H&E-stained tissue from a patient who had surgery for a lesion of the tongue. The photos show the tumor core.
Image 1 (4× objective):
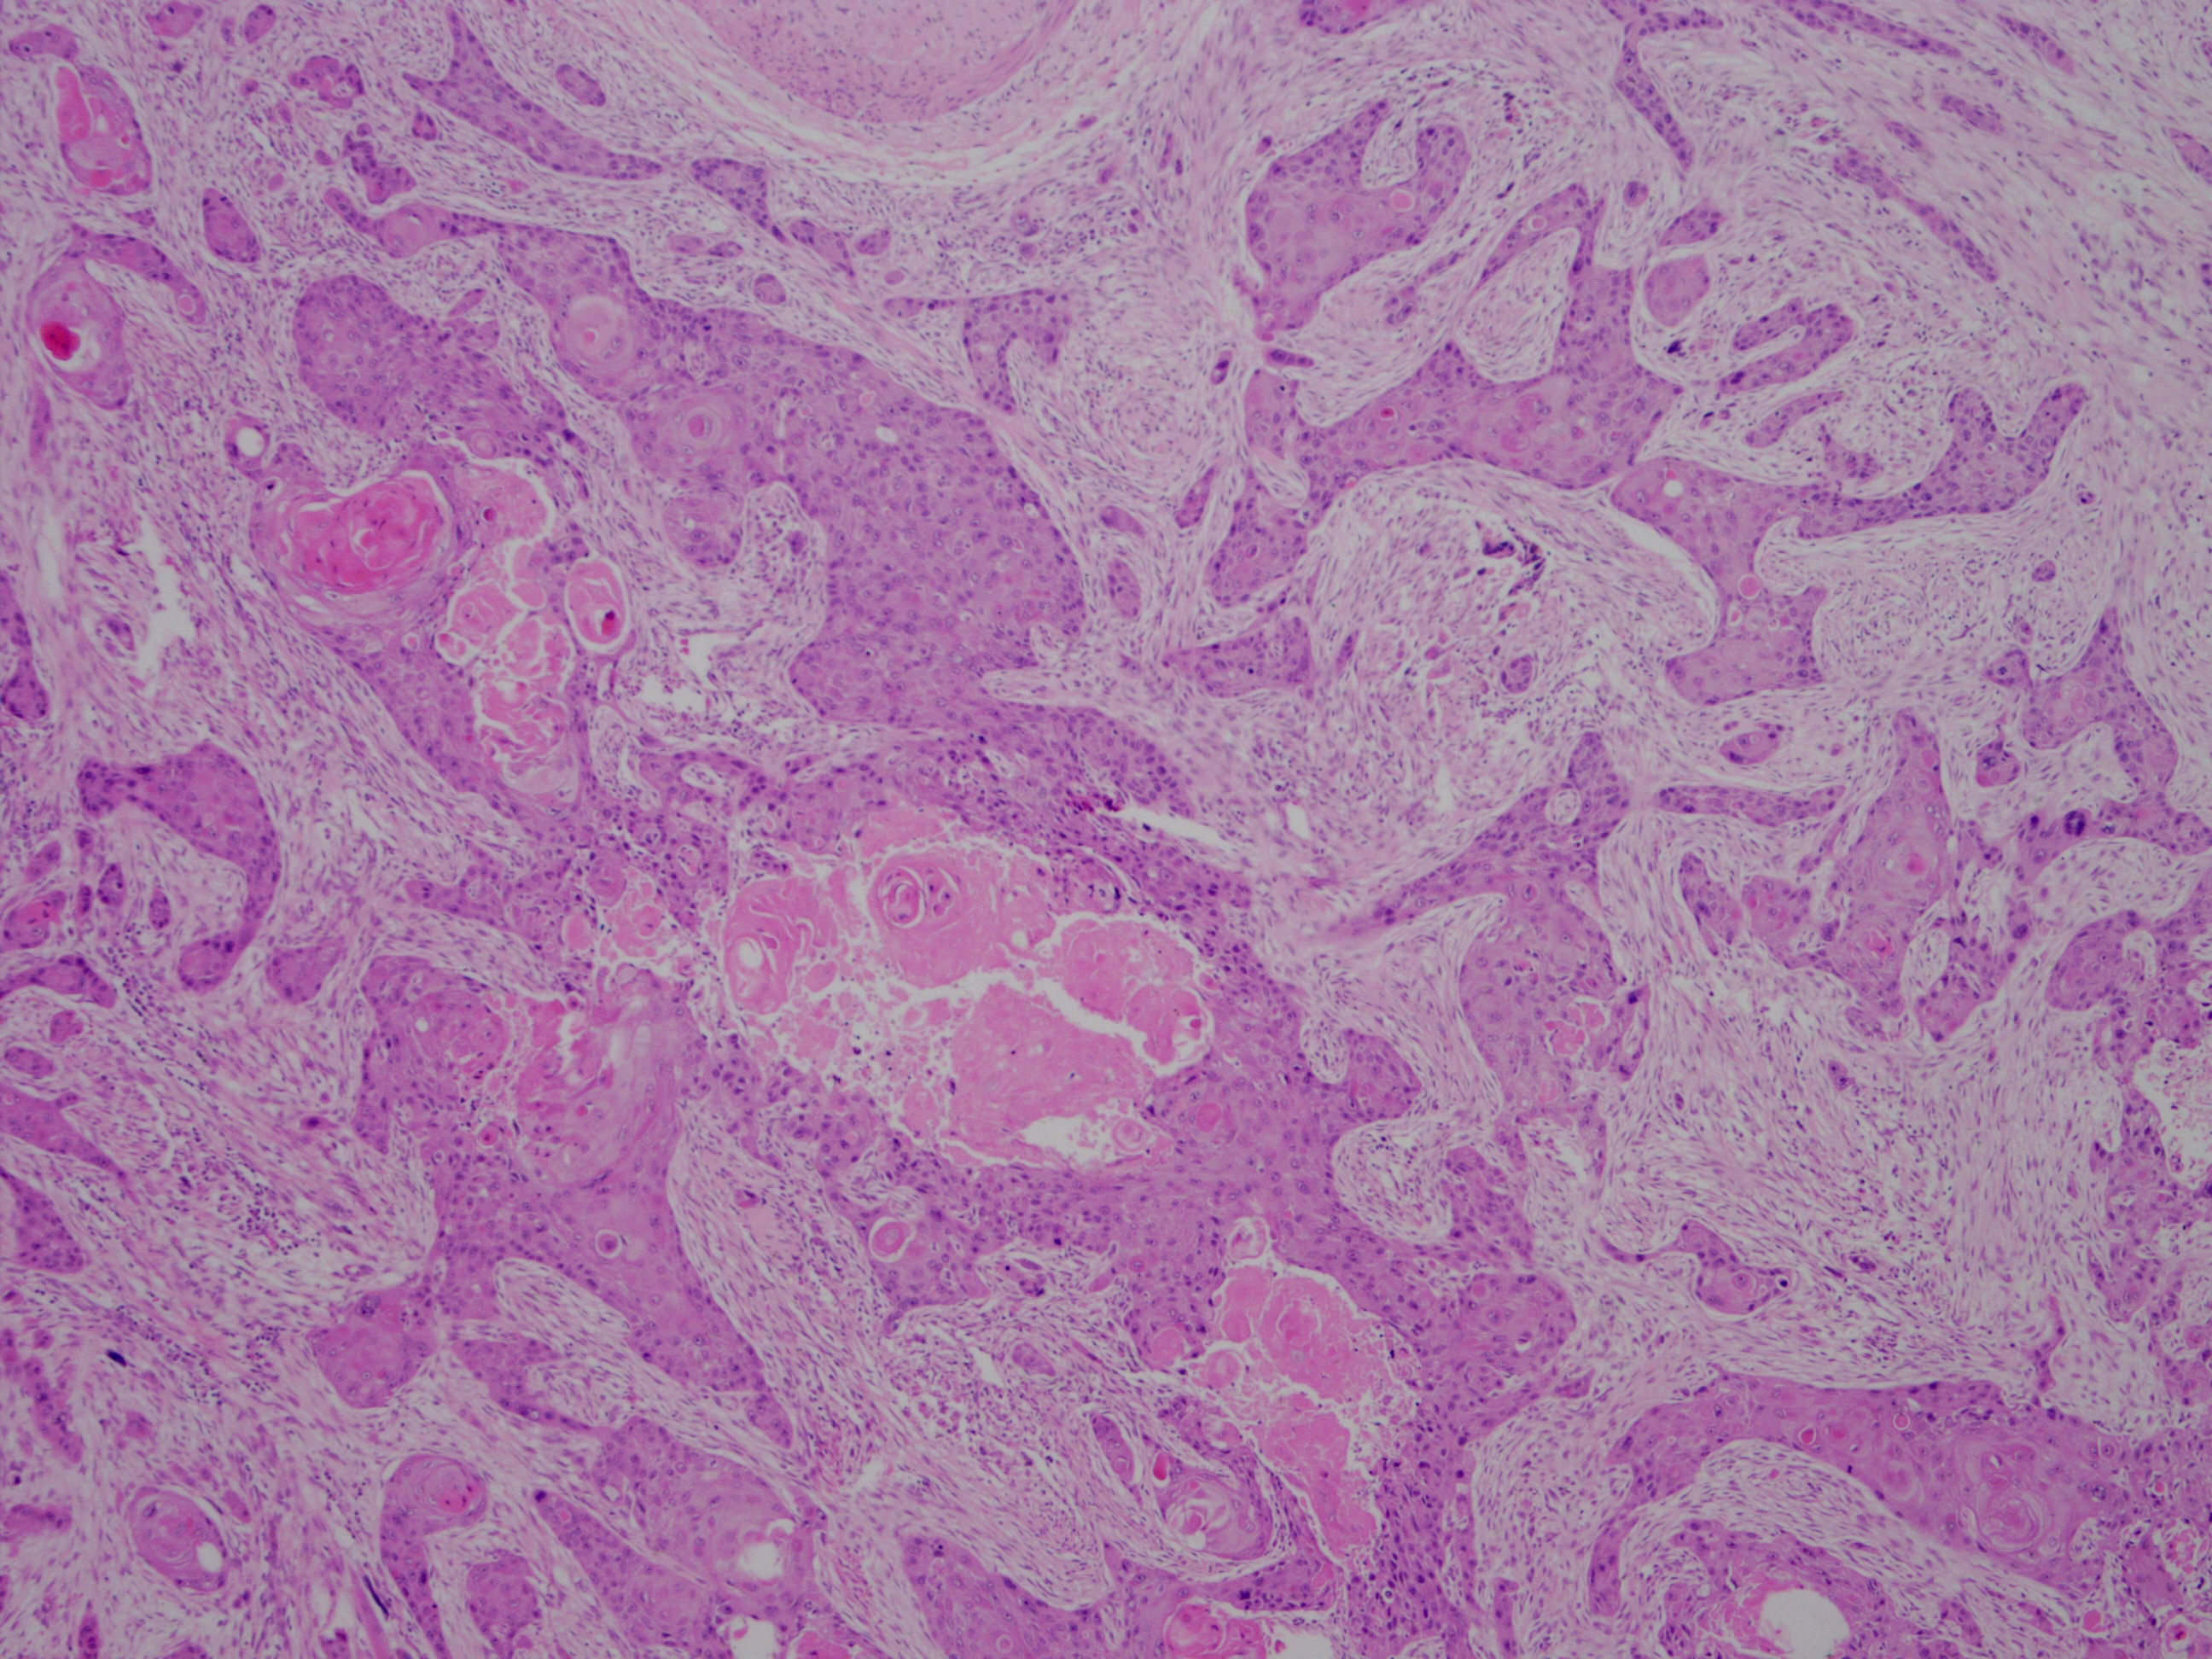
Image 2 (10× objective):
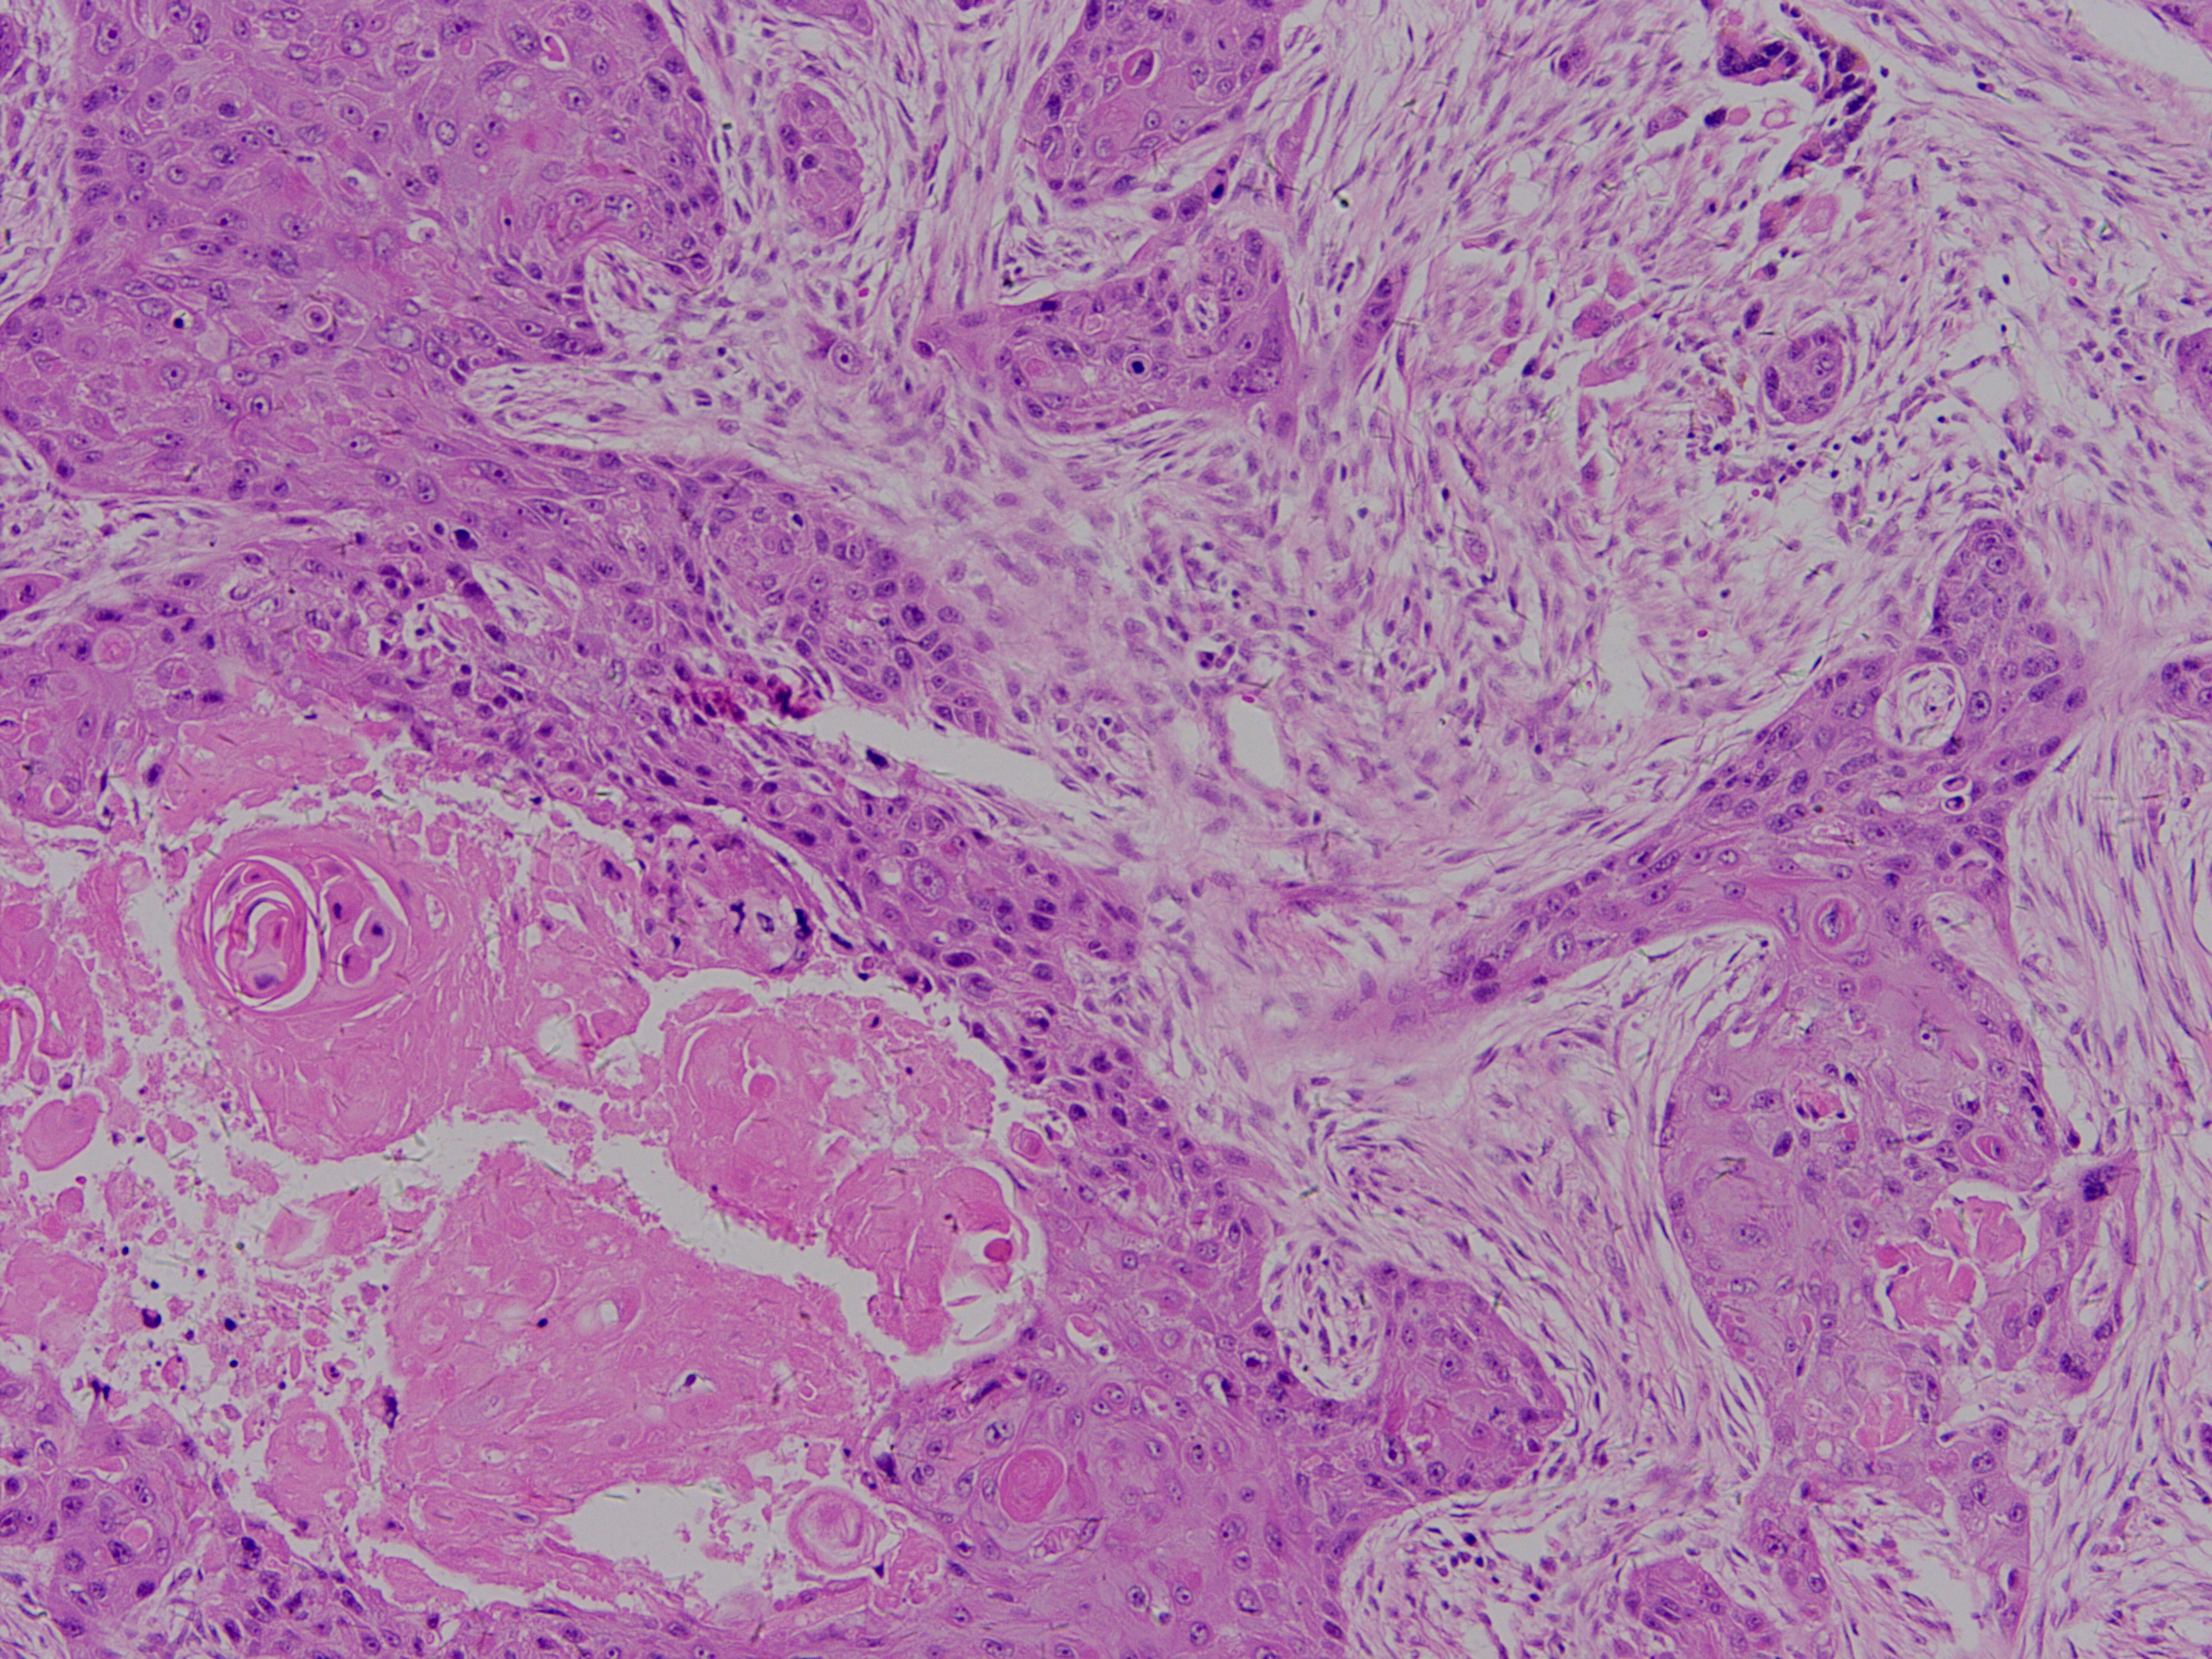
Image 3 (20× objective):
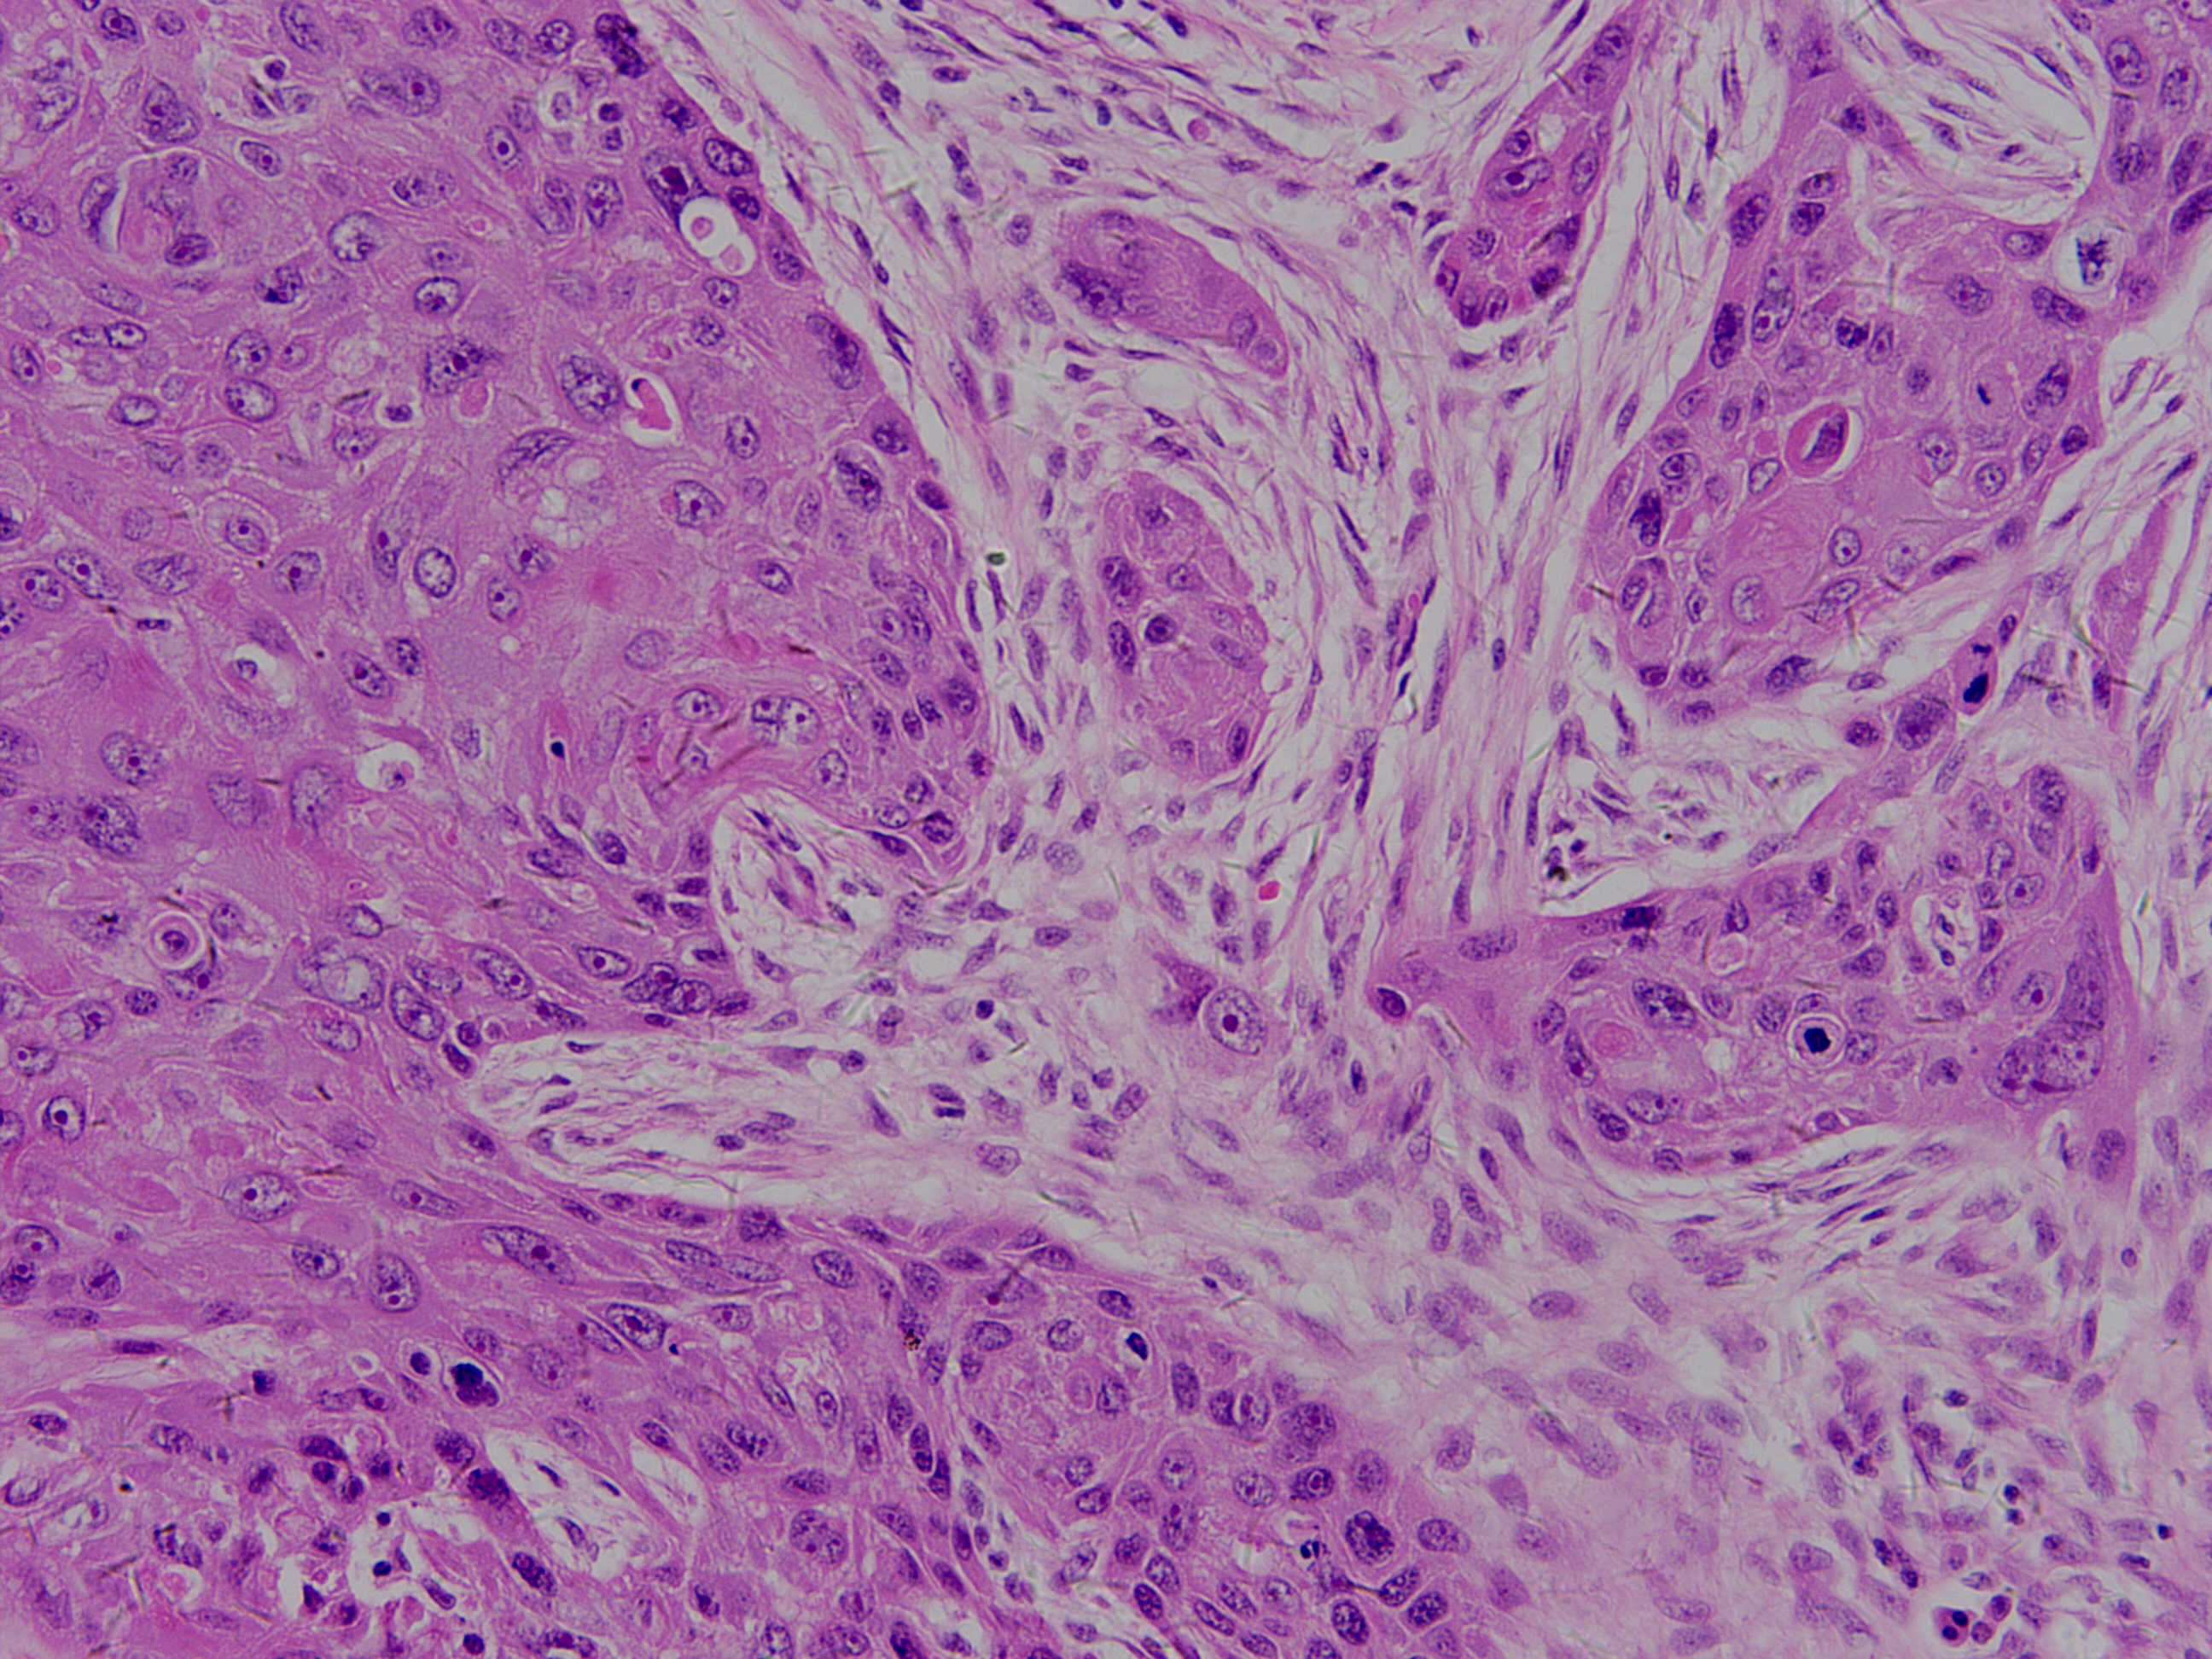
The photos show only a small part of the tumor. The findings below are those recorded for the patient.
Pathology gave a diagnosis of oral squamous cell carcinoma, poorly differentiated. The record also documents perineural invasion and lymph node metastasis. The record does not list intravascular tumor emboli. The resection margin was recorded as negative.